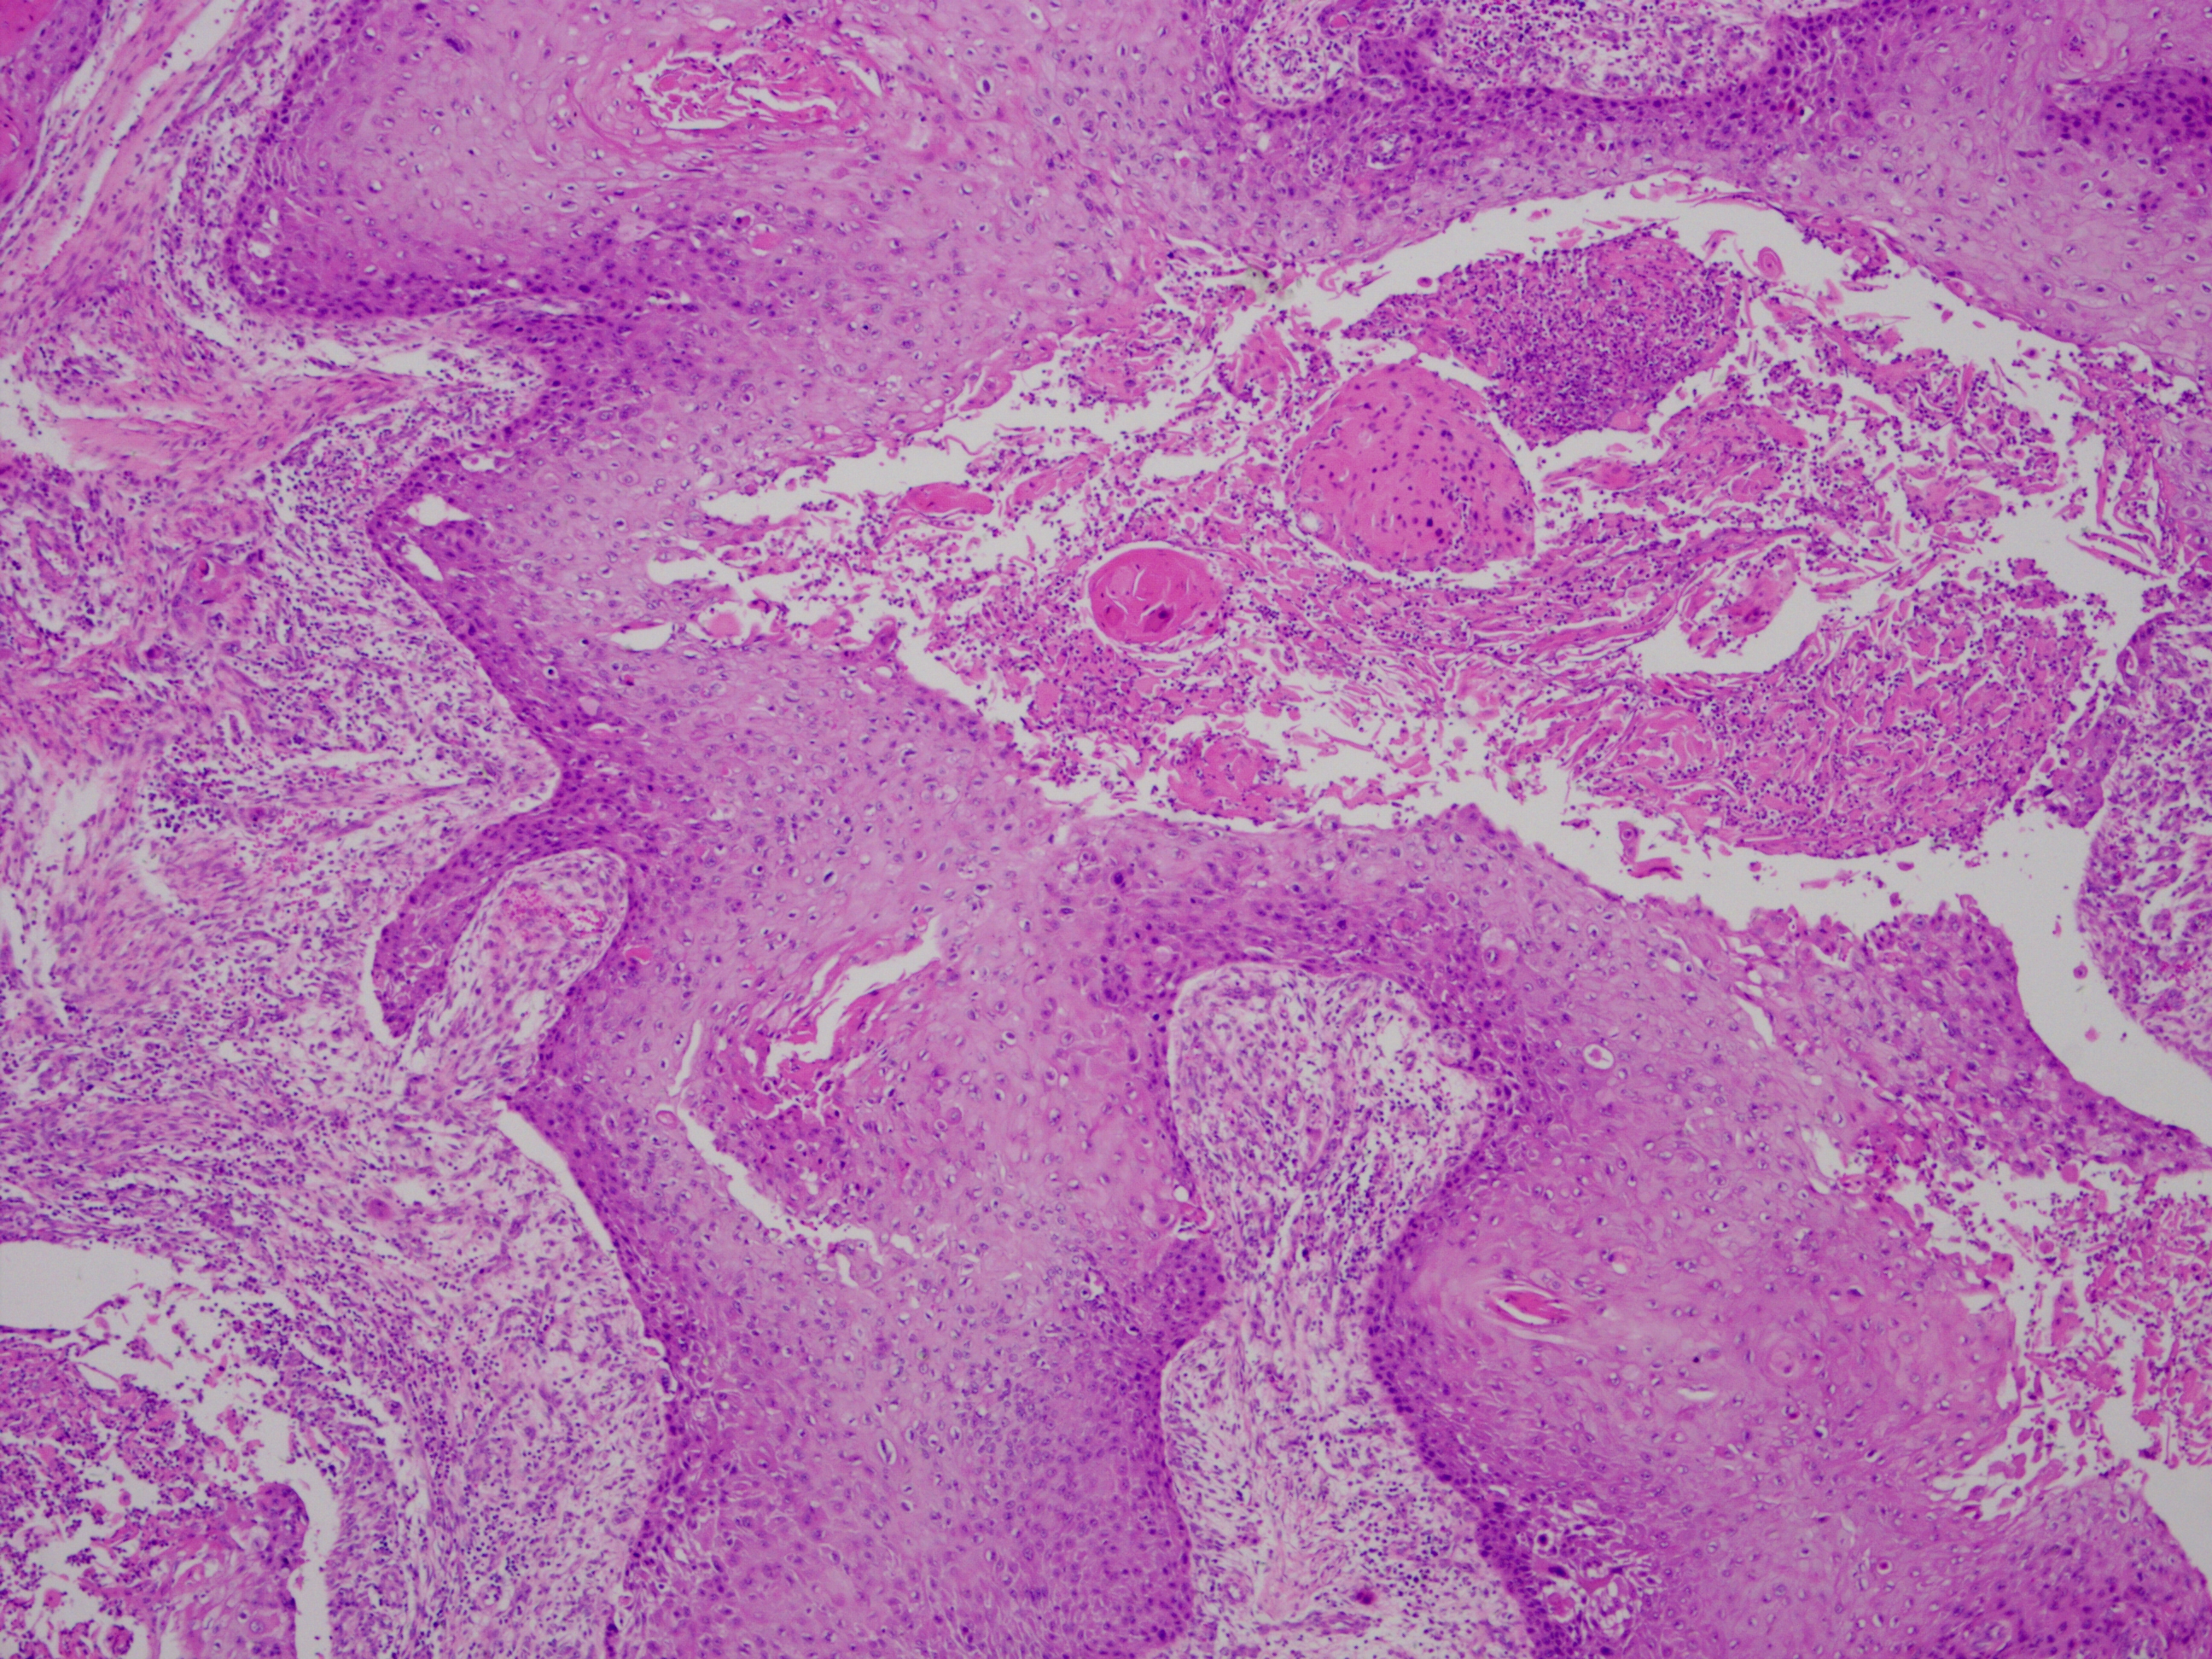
Above: ×40.
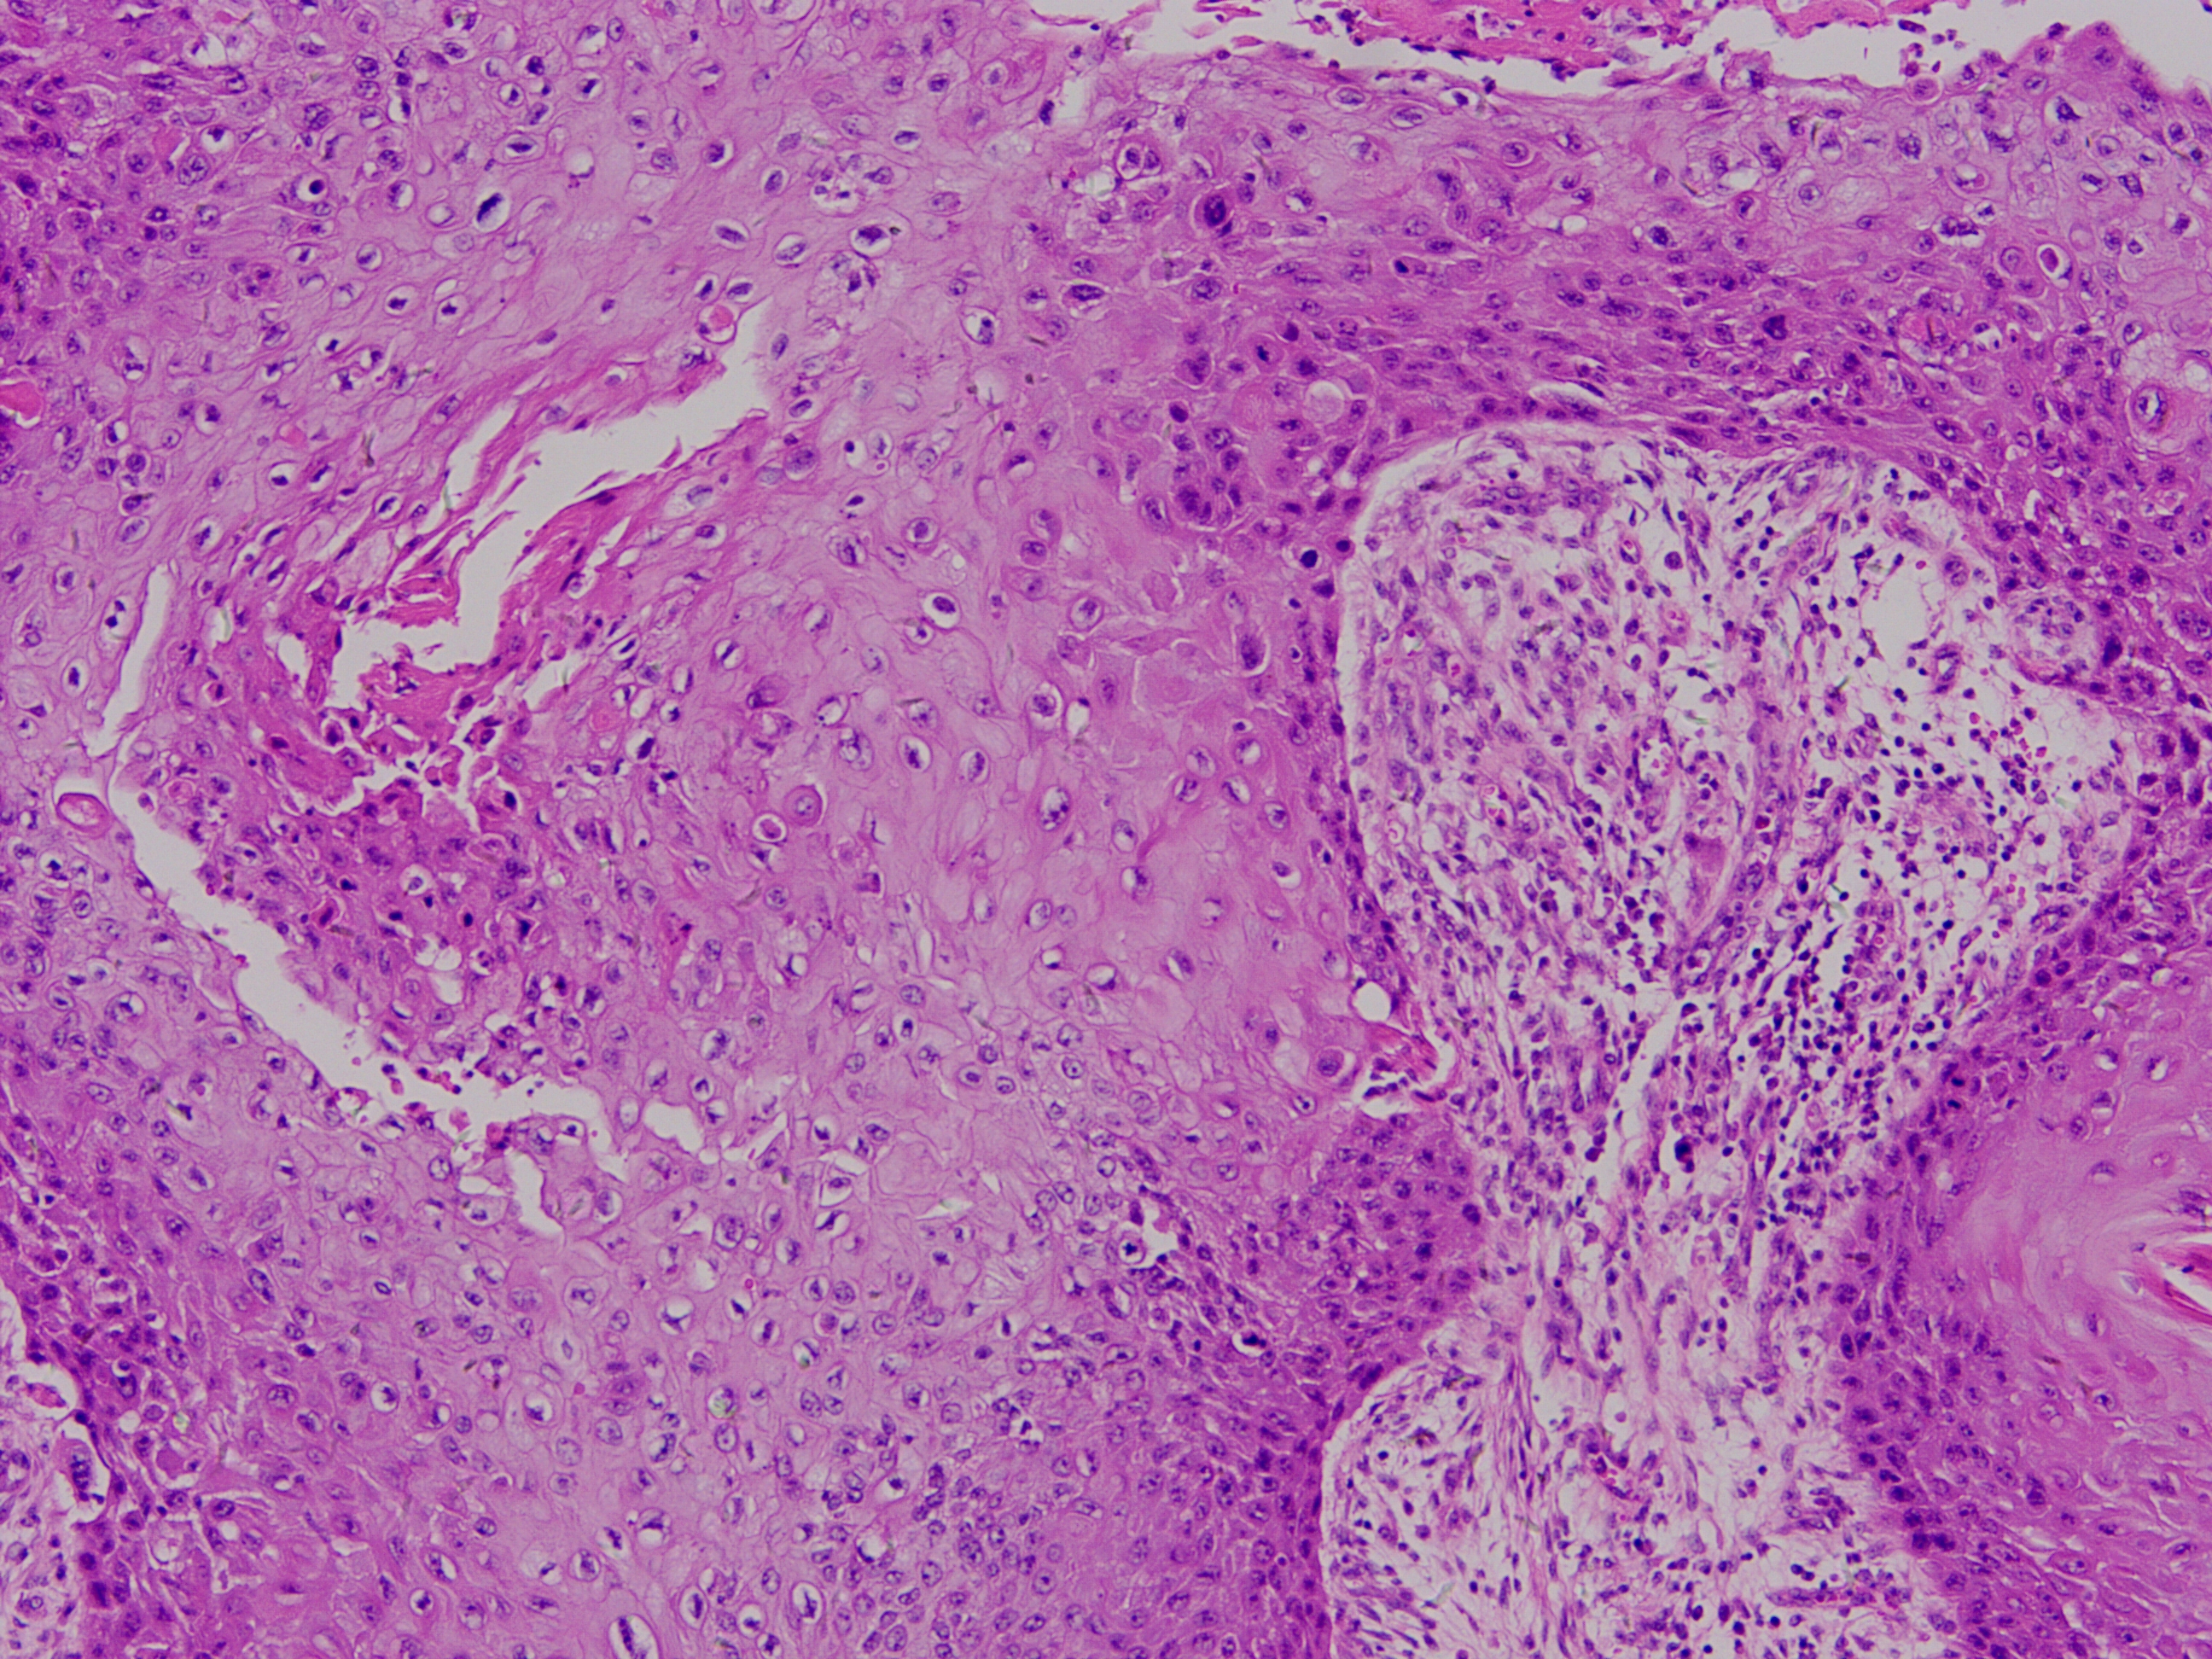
Above: ×100.
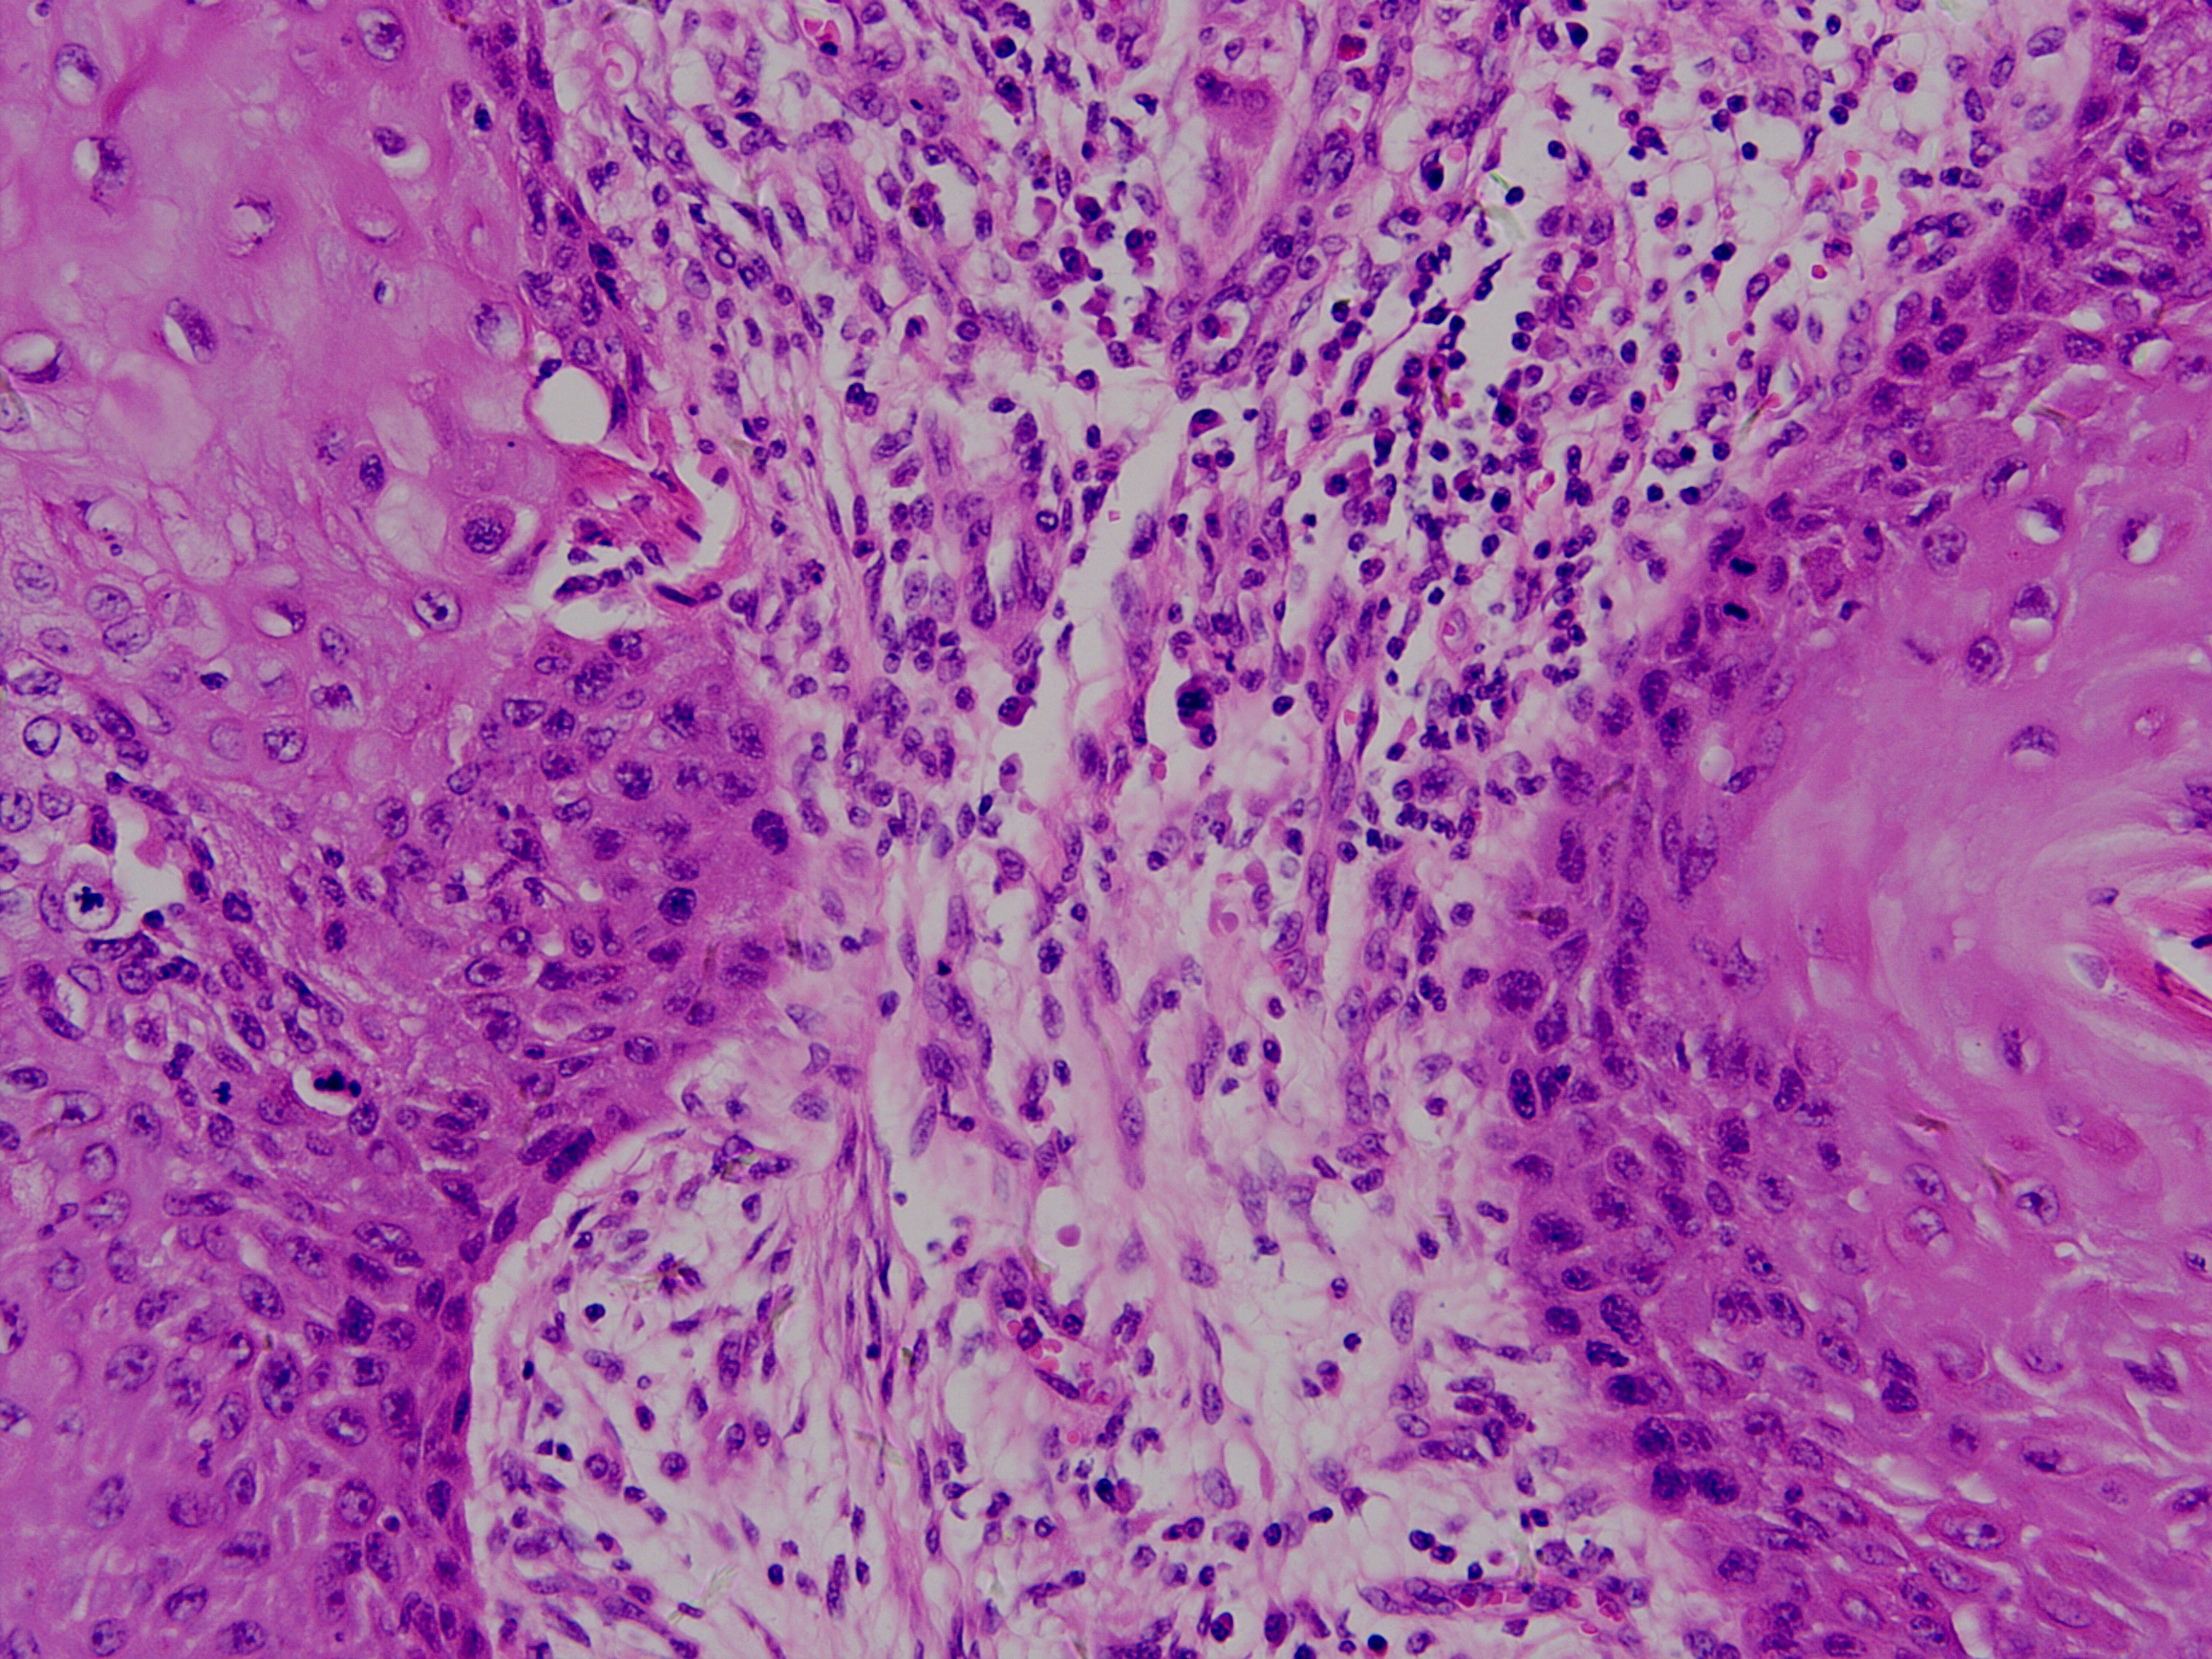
Above: ×200.
Three views of one area: a lesion removed from the oropharynx or palate, stained with H&E, showing the tumor core.
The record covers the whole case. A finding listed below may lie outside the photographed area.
The patient's tumor was reported as squamous cell carcinoma (SCC), poorly differentiated. The record notes metastasis to head and neck lymph nodes. The record does not list perineural invasion or vascular invasion. The record gives the surgical margin as clear of tumor.